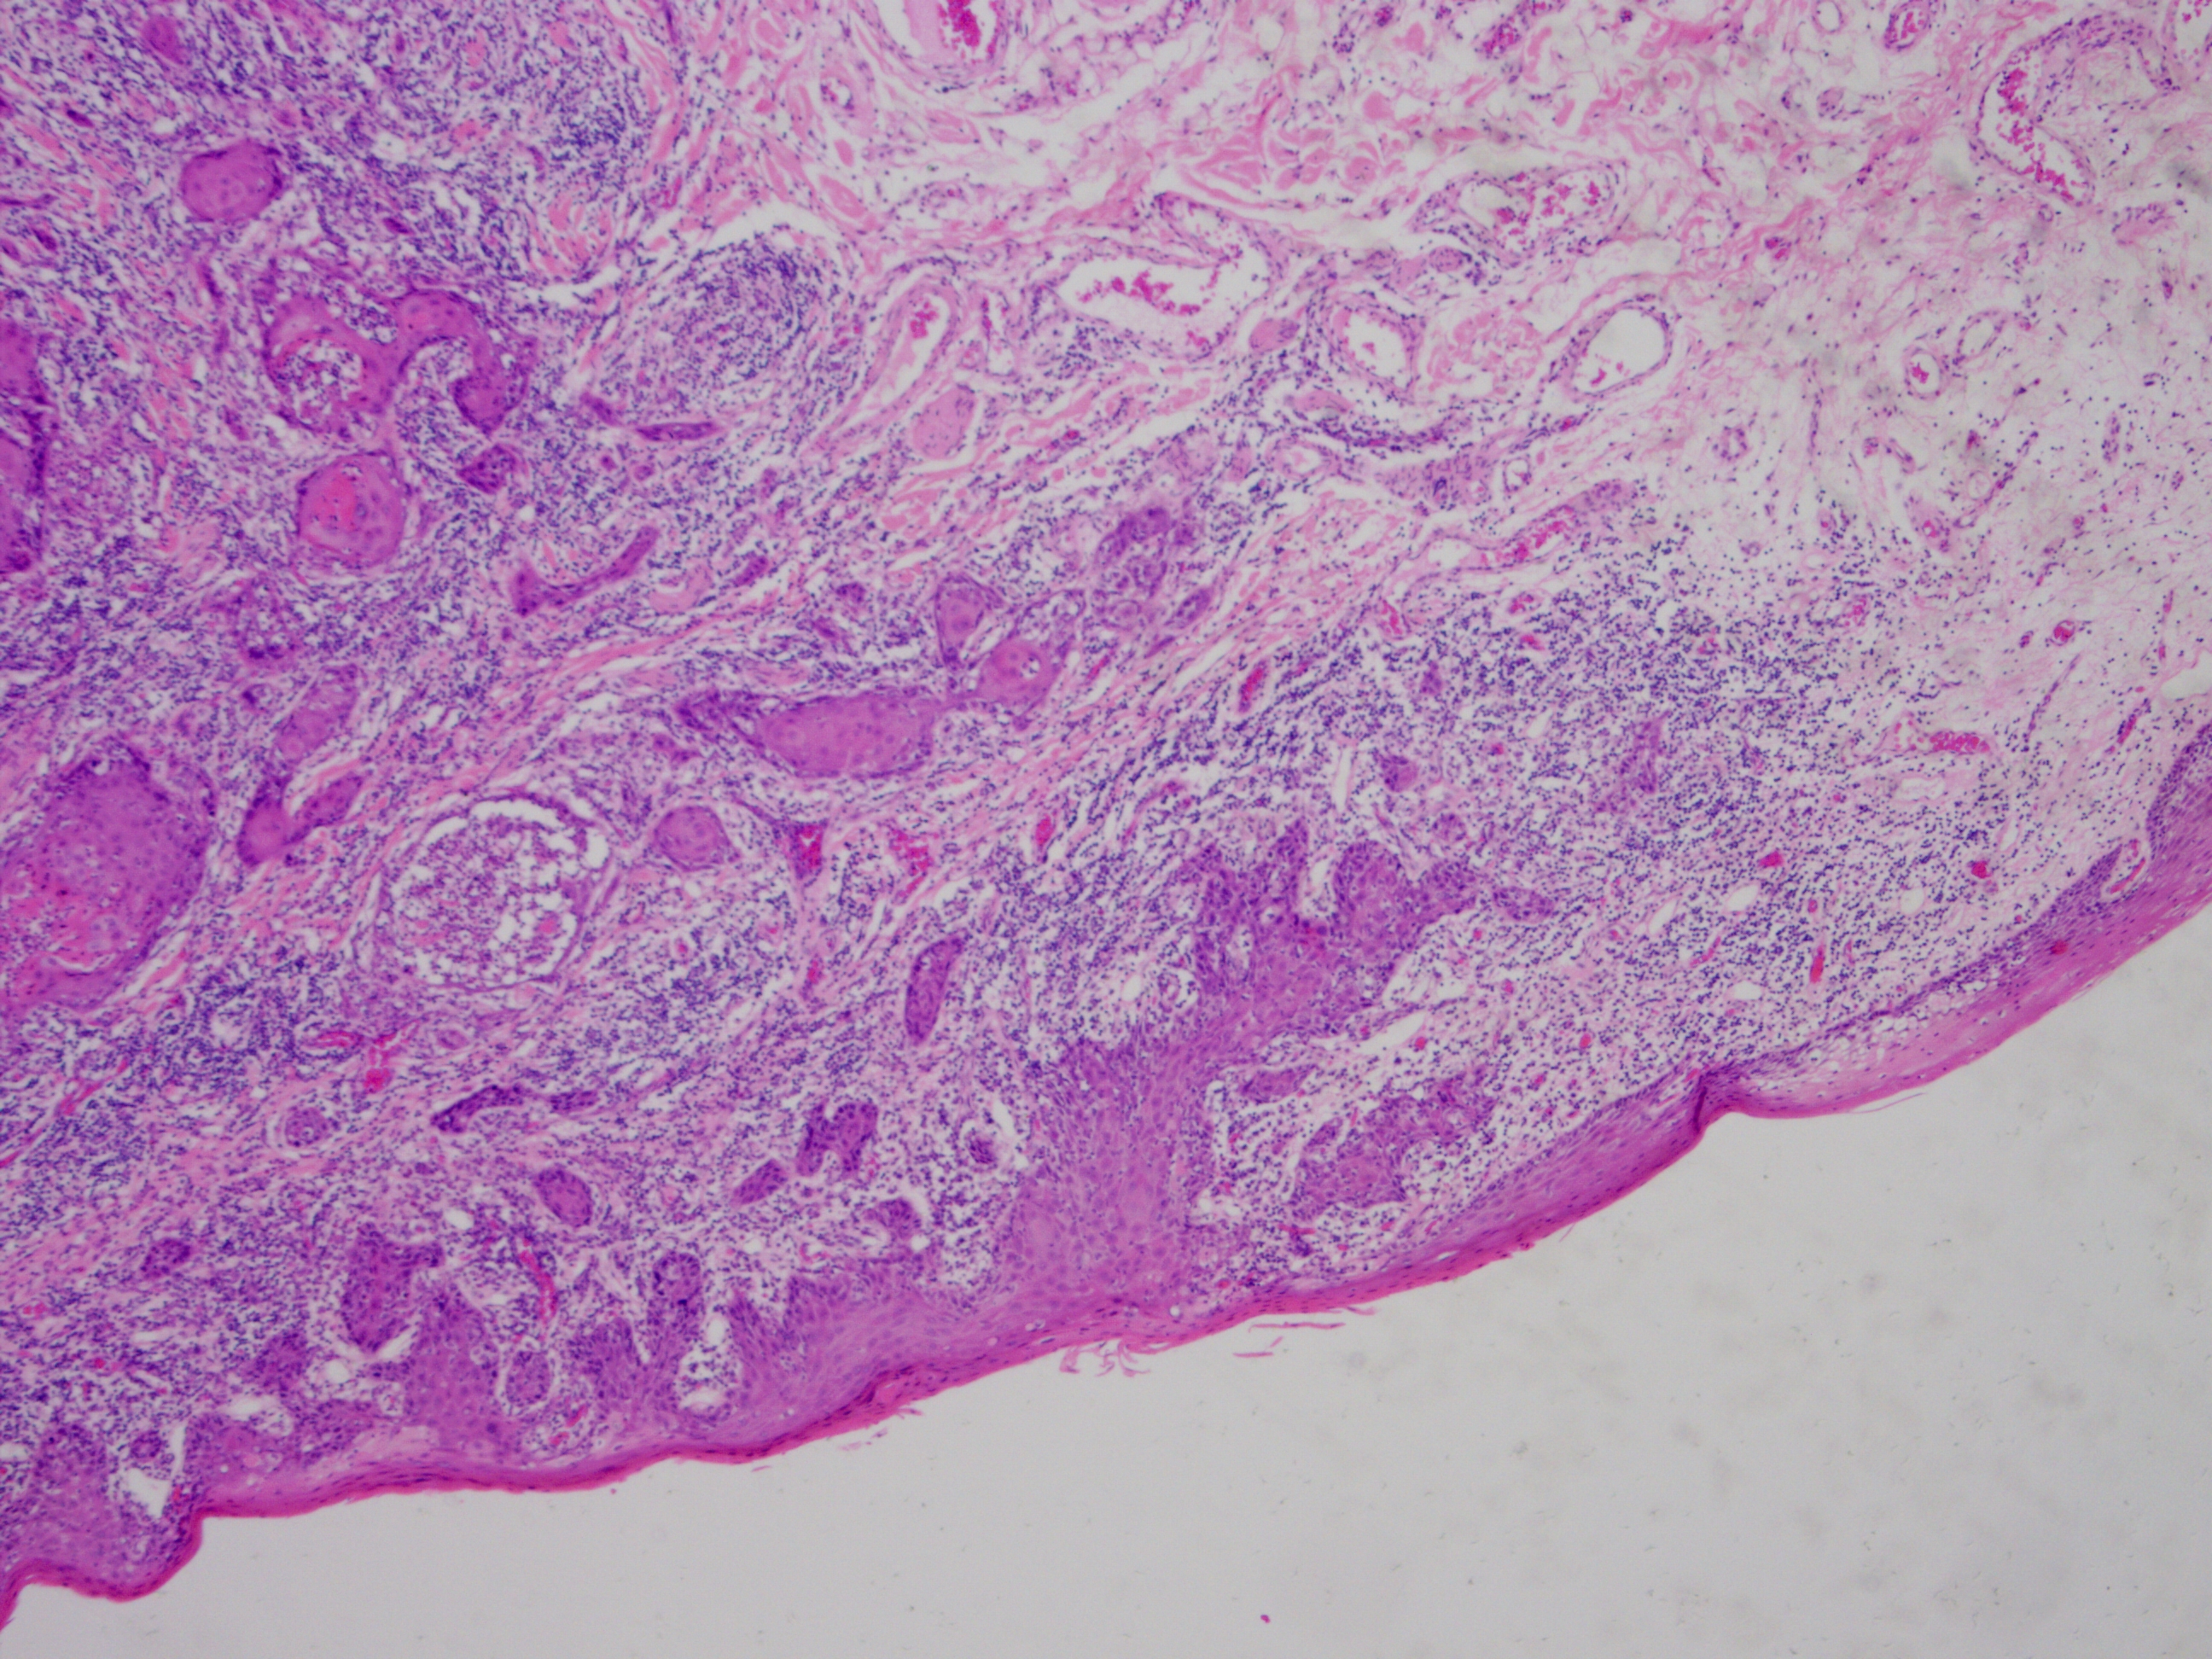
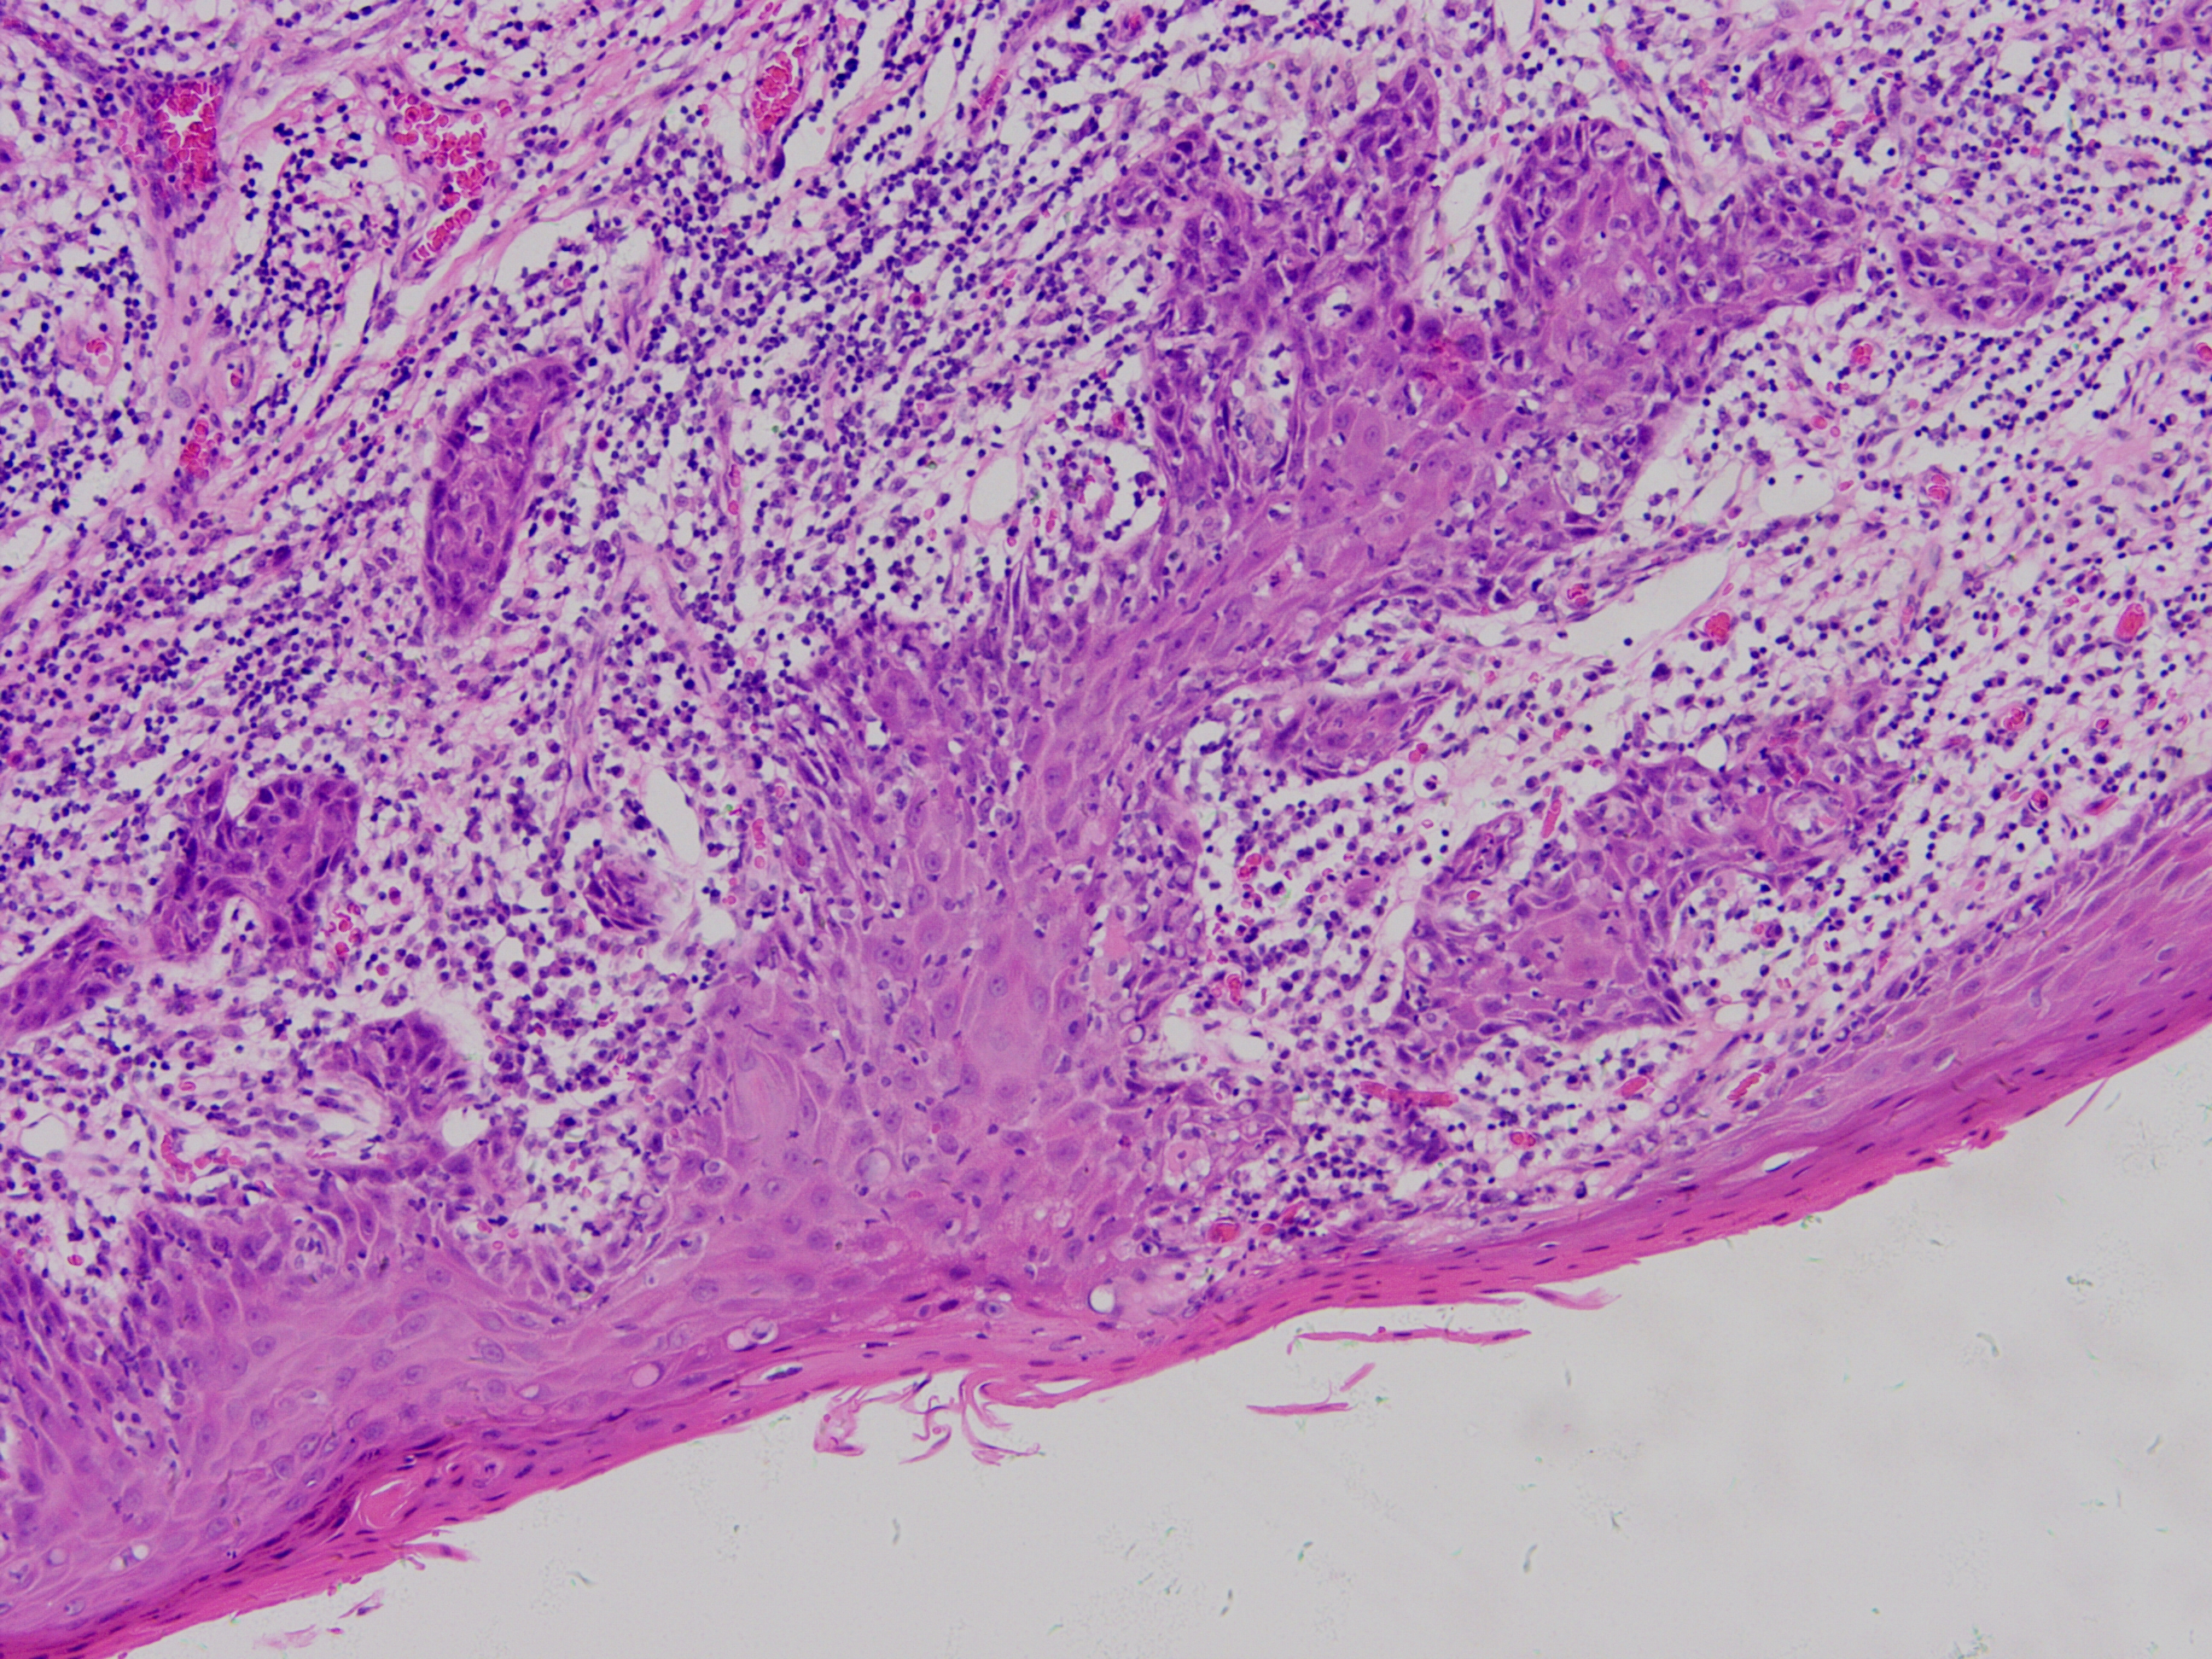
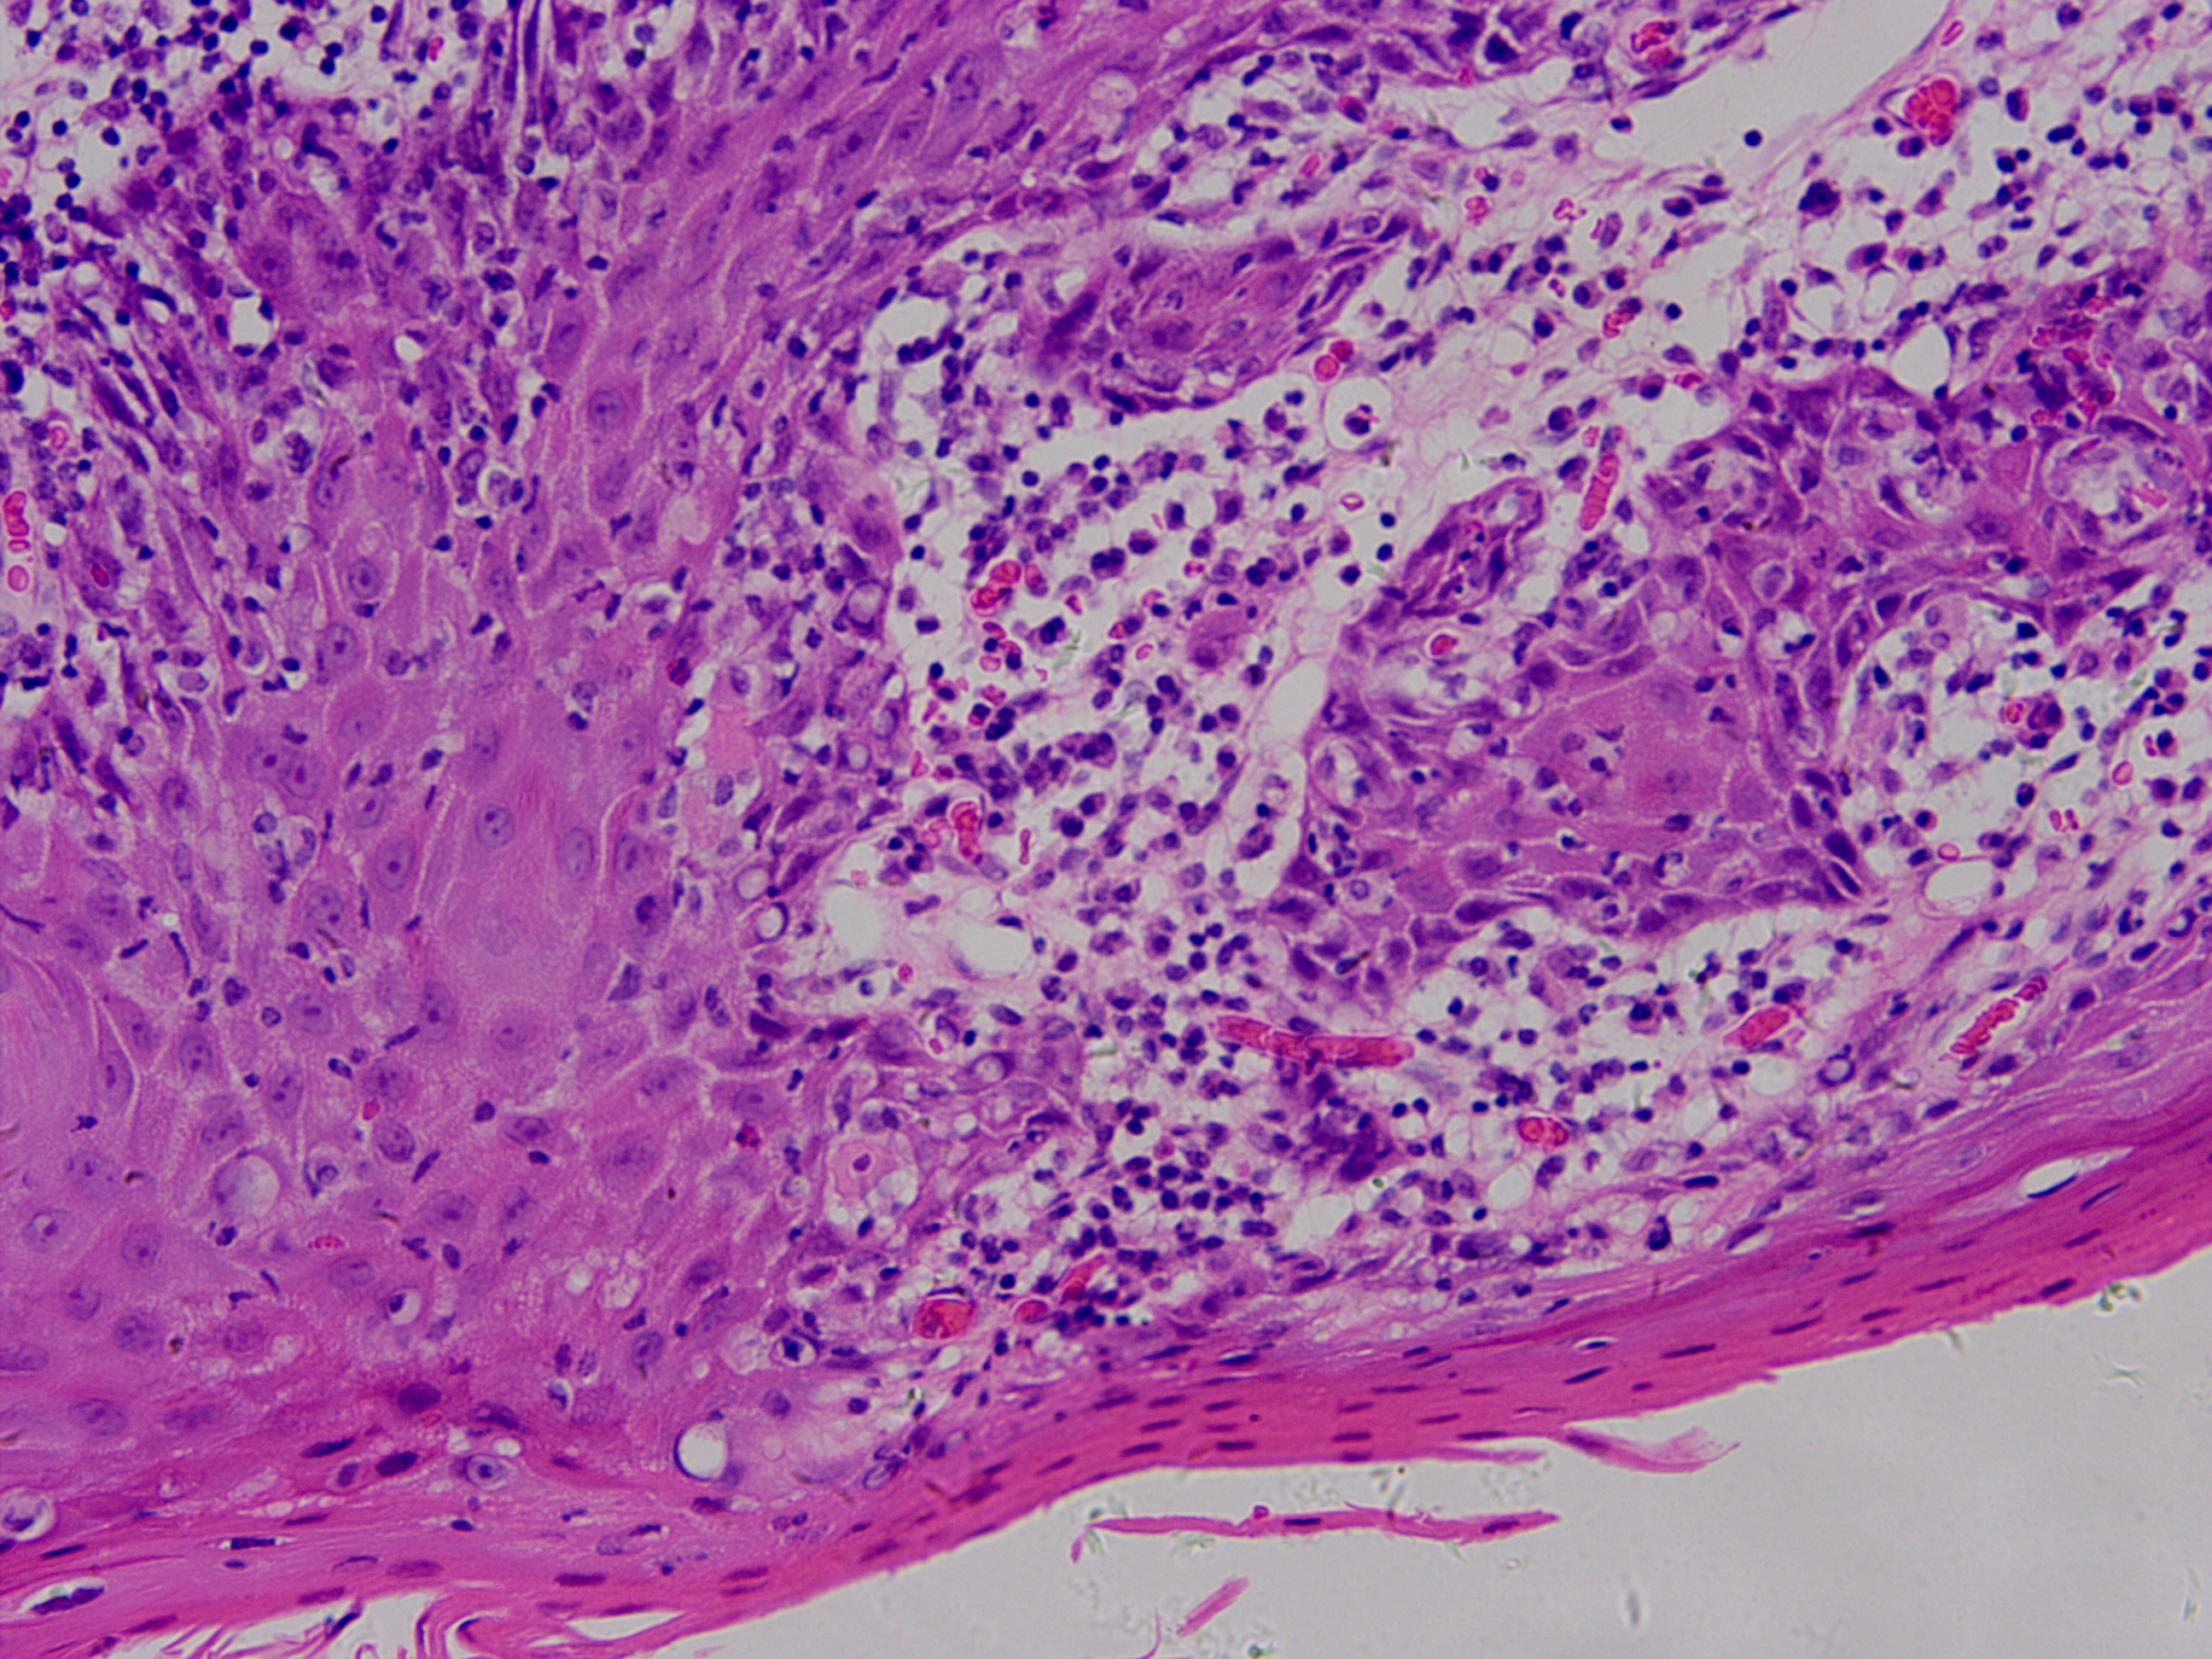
Paraffin section from the inner cheek, H&E: three views of one area from the tumor at ×40, ×100 and ×200, in that order.
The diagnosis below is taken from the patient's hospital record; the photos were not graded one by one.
Pathology gave a diagnosis of moderately differentiated oral squamous cell carcinoma.